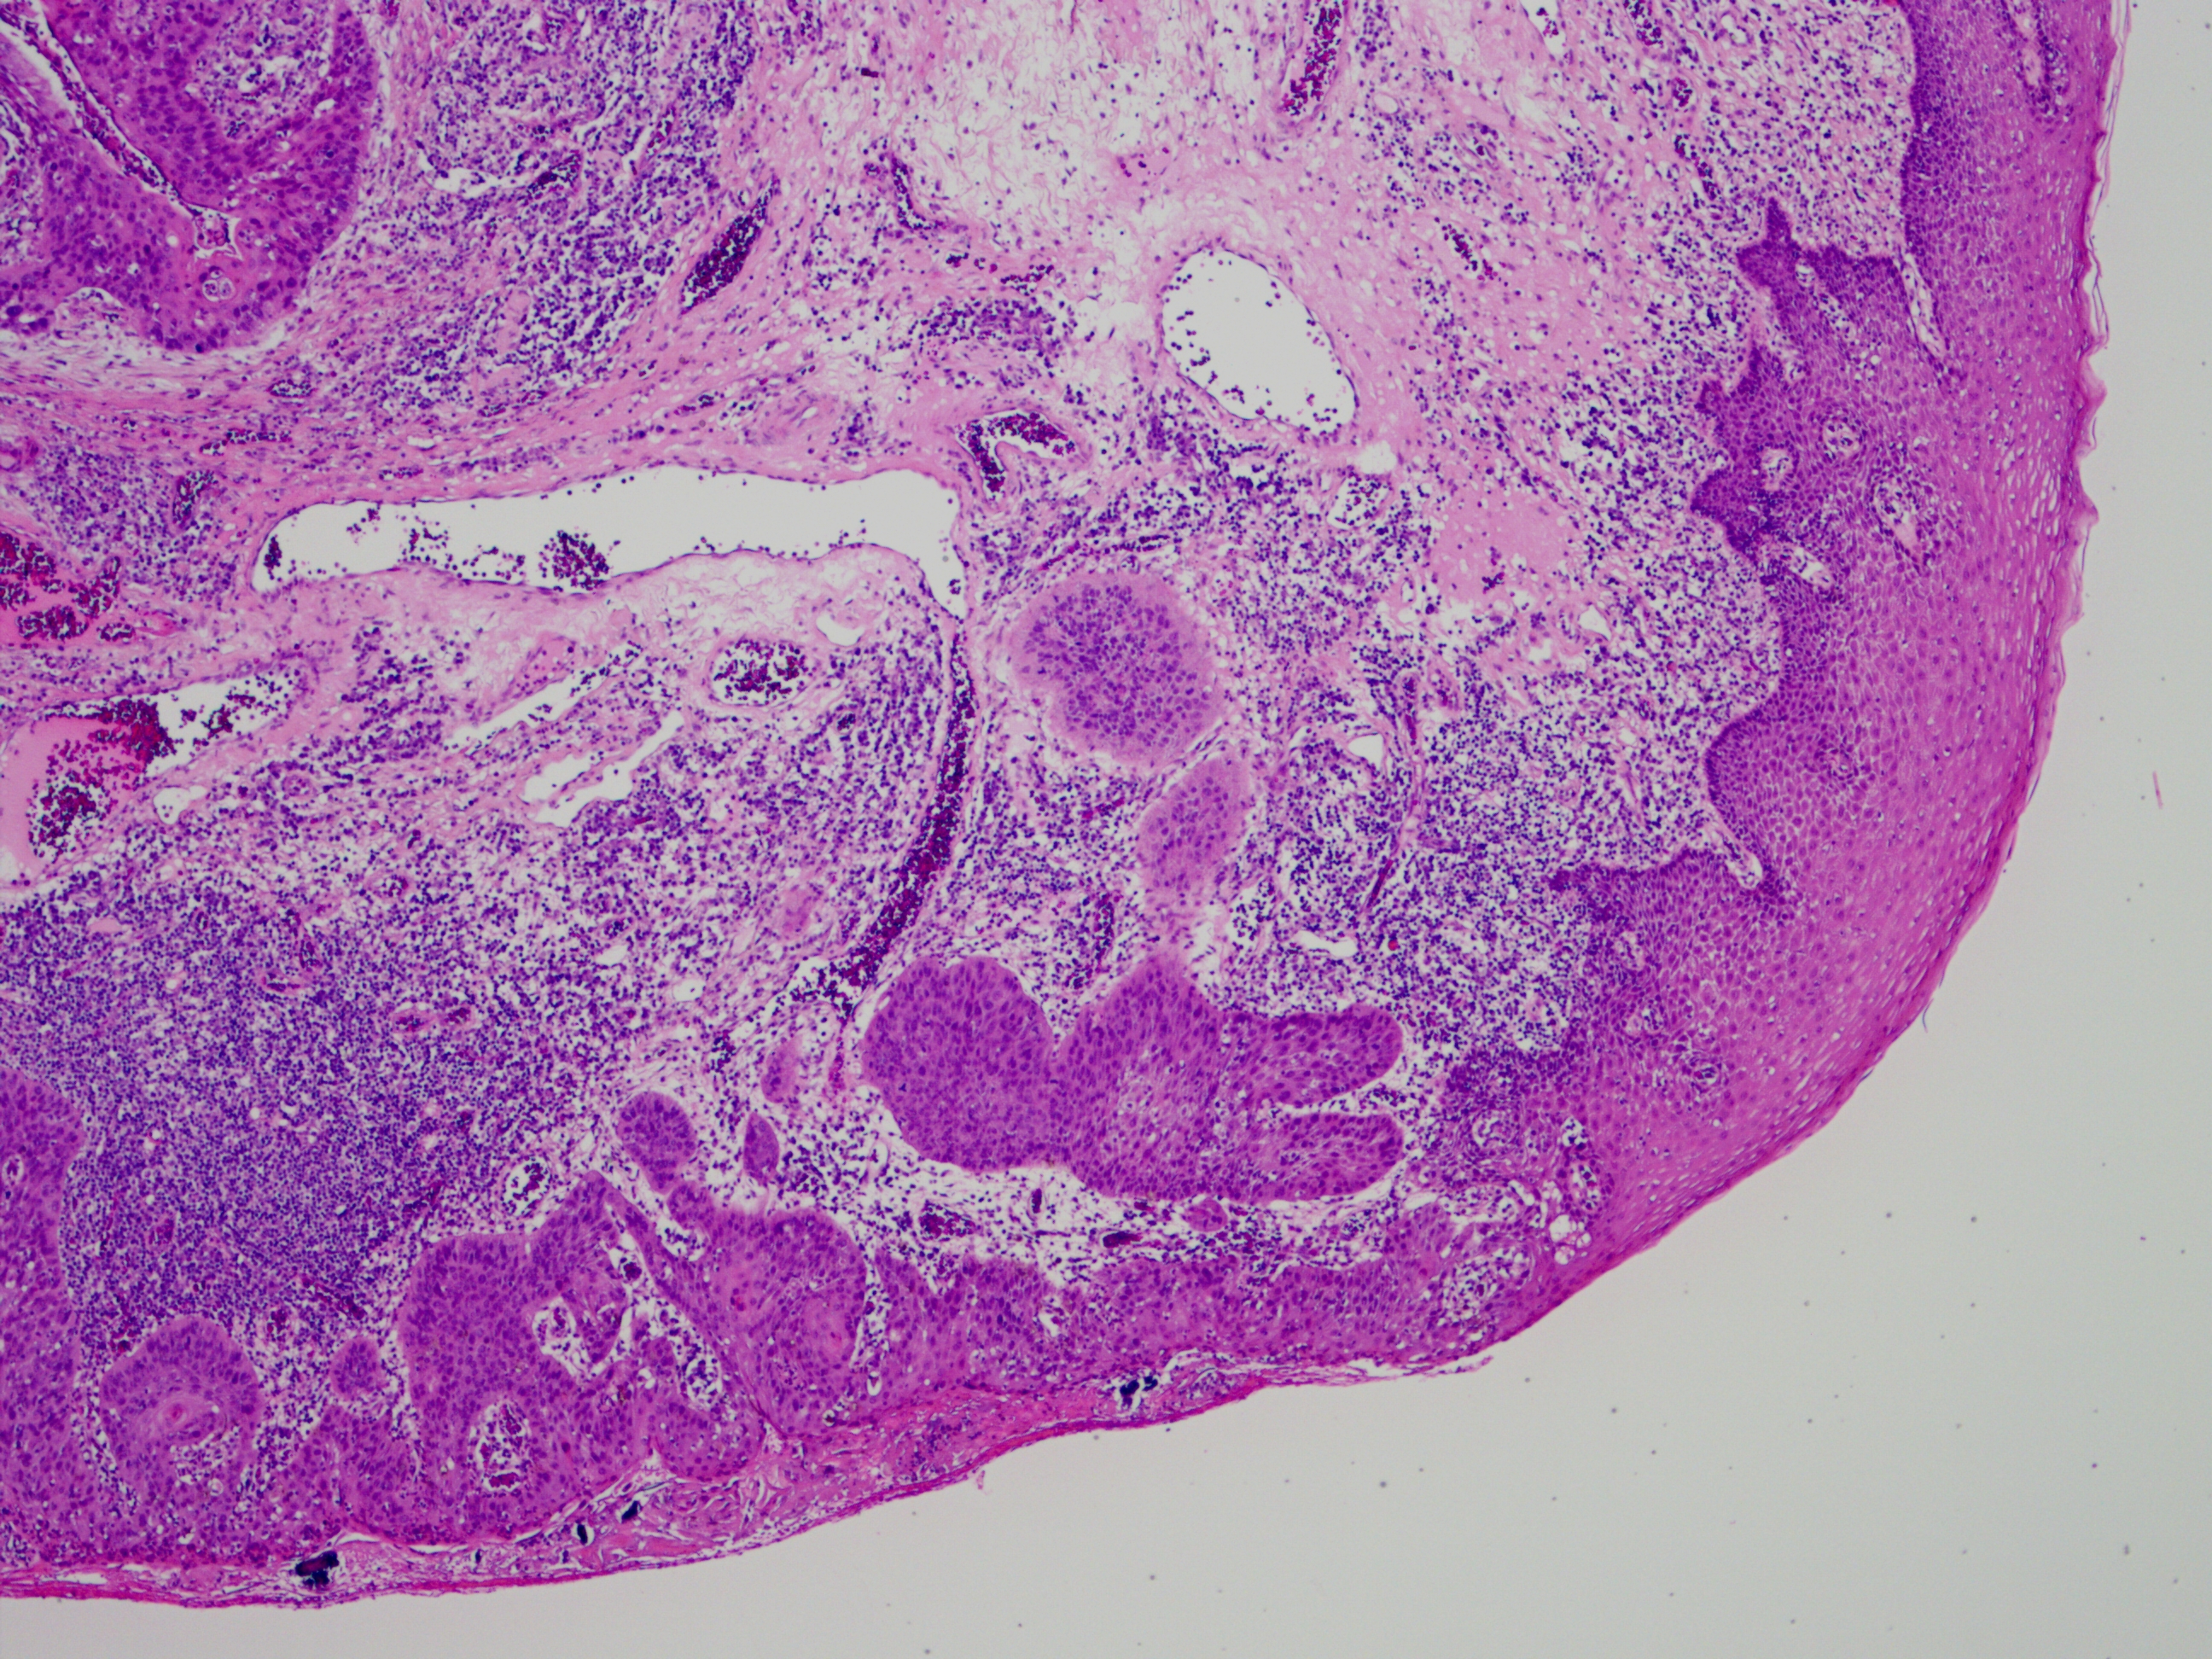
Figure 1. H&E, original magnification ×40.
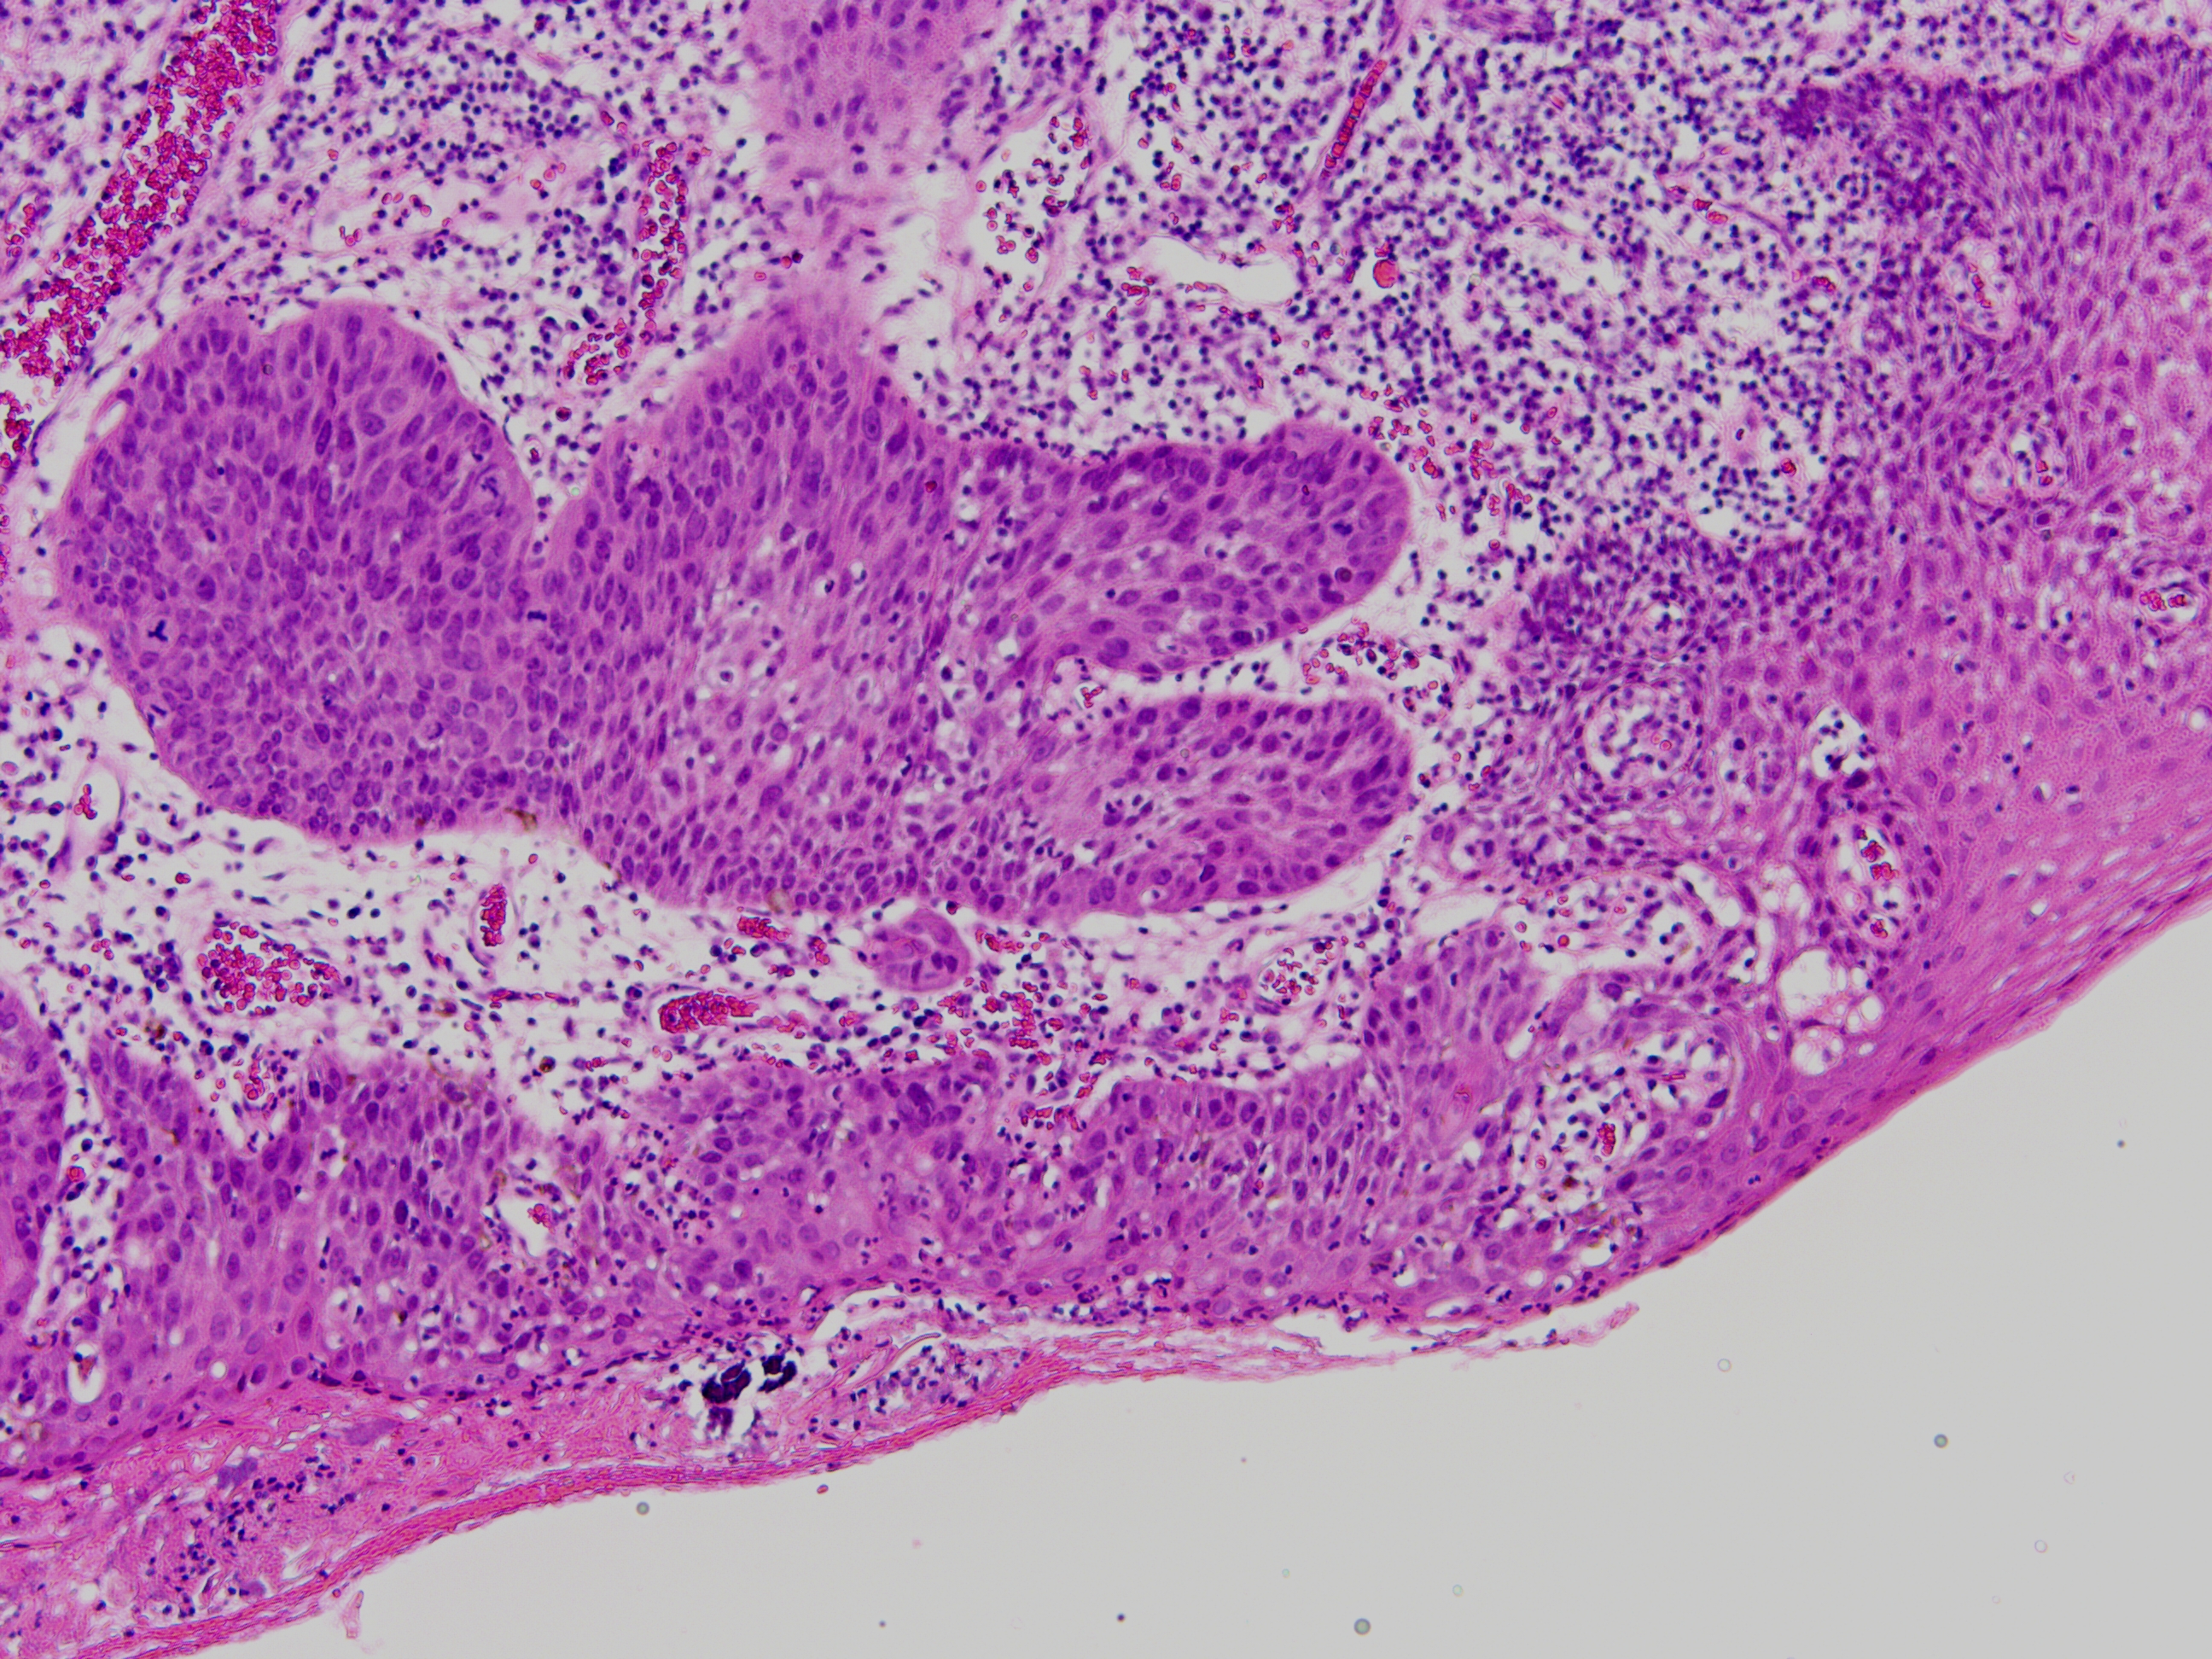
Figure 2. H&E, original magnification ×100.
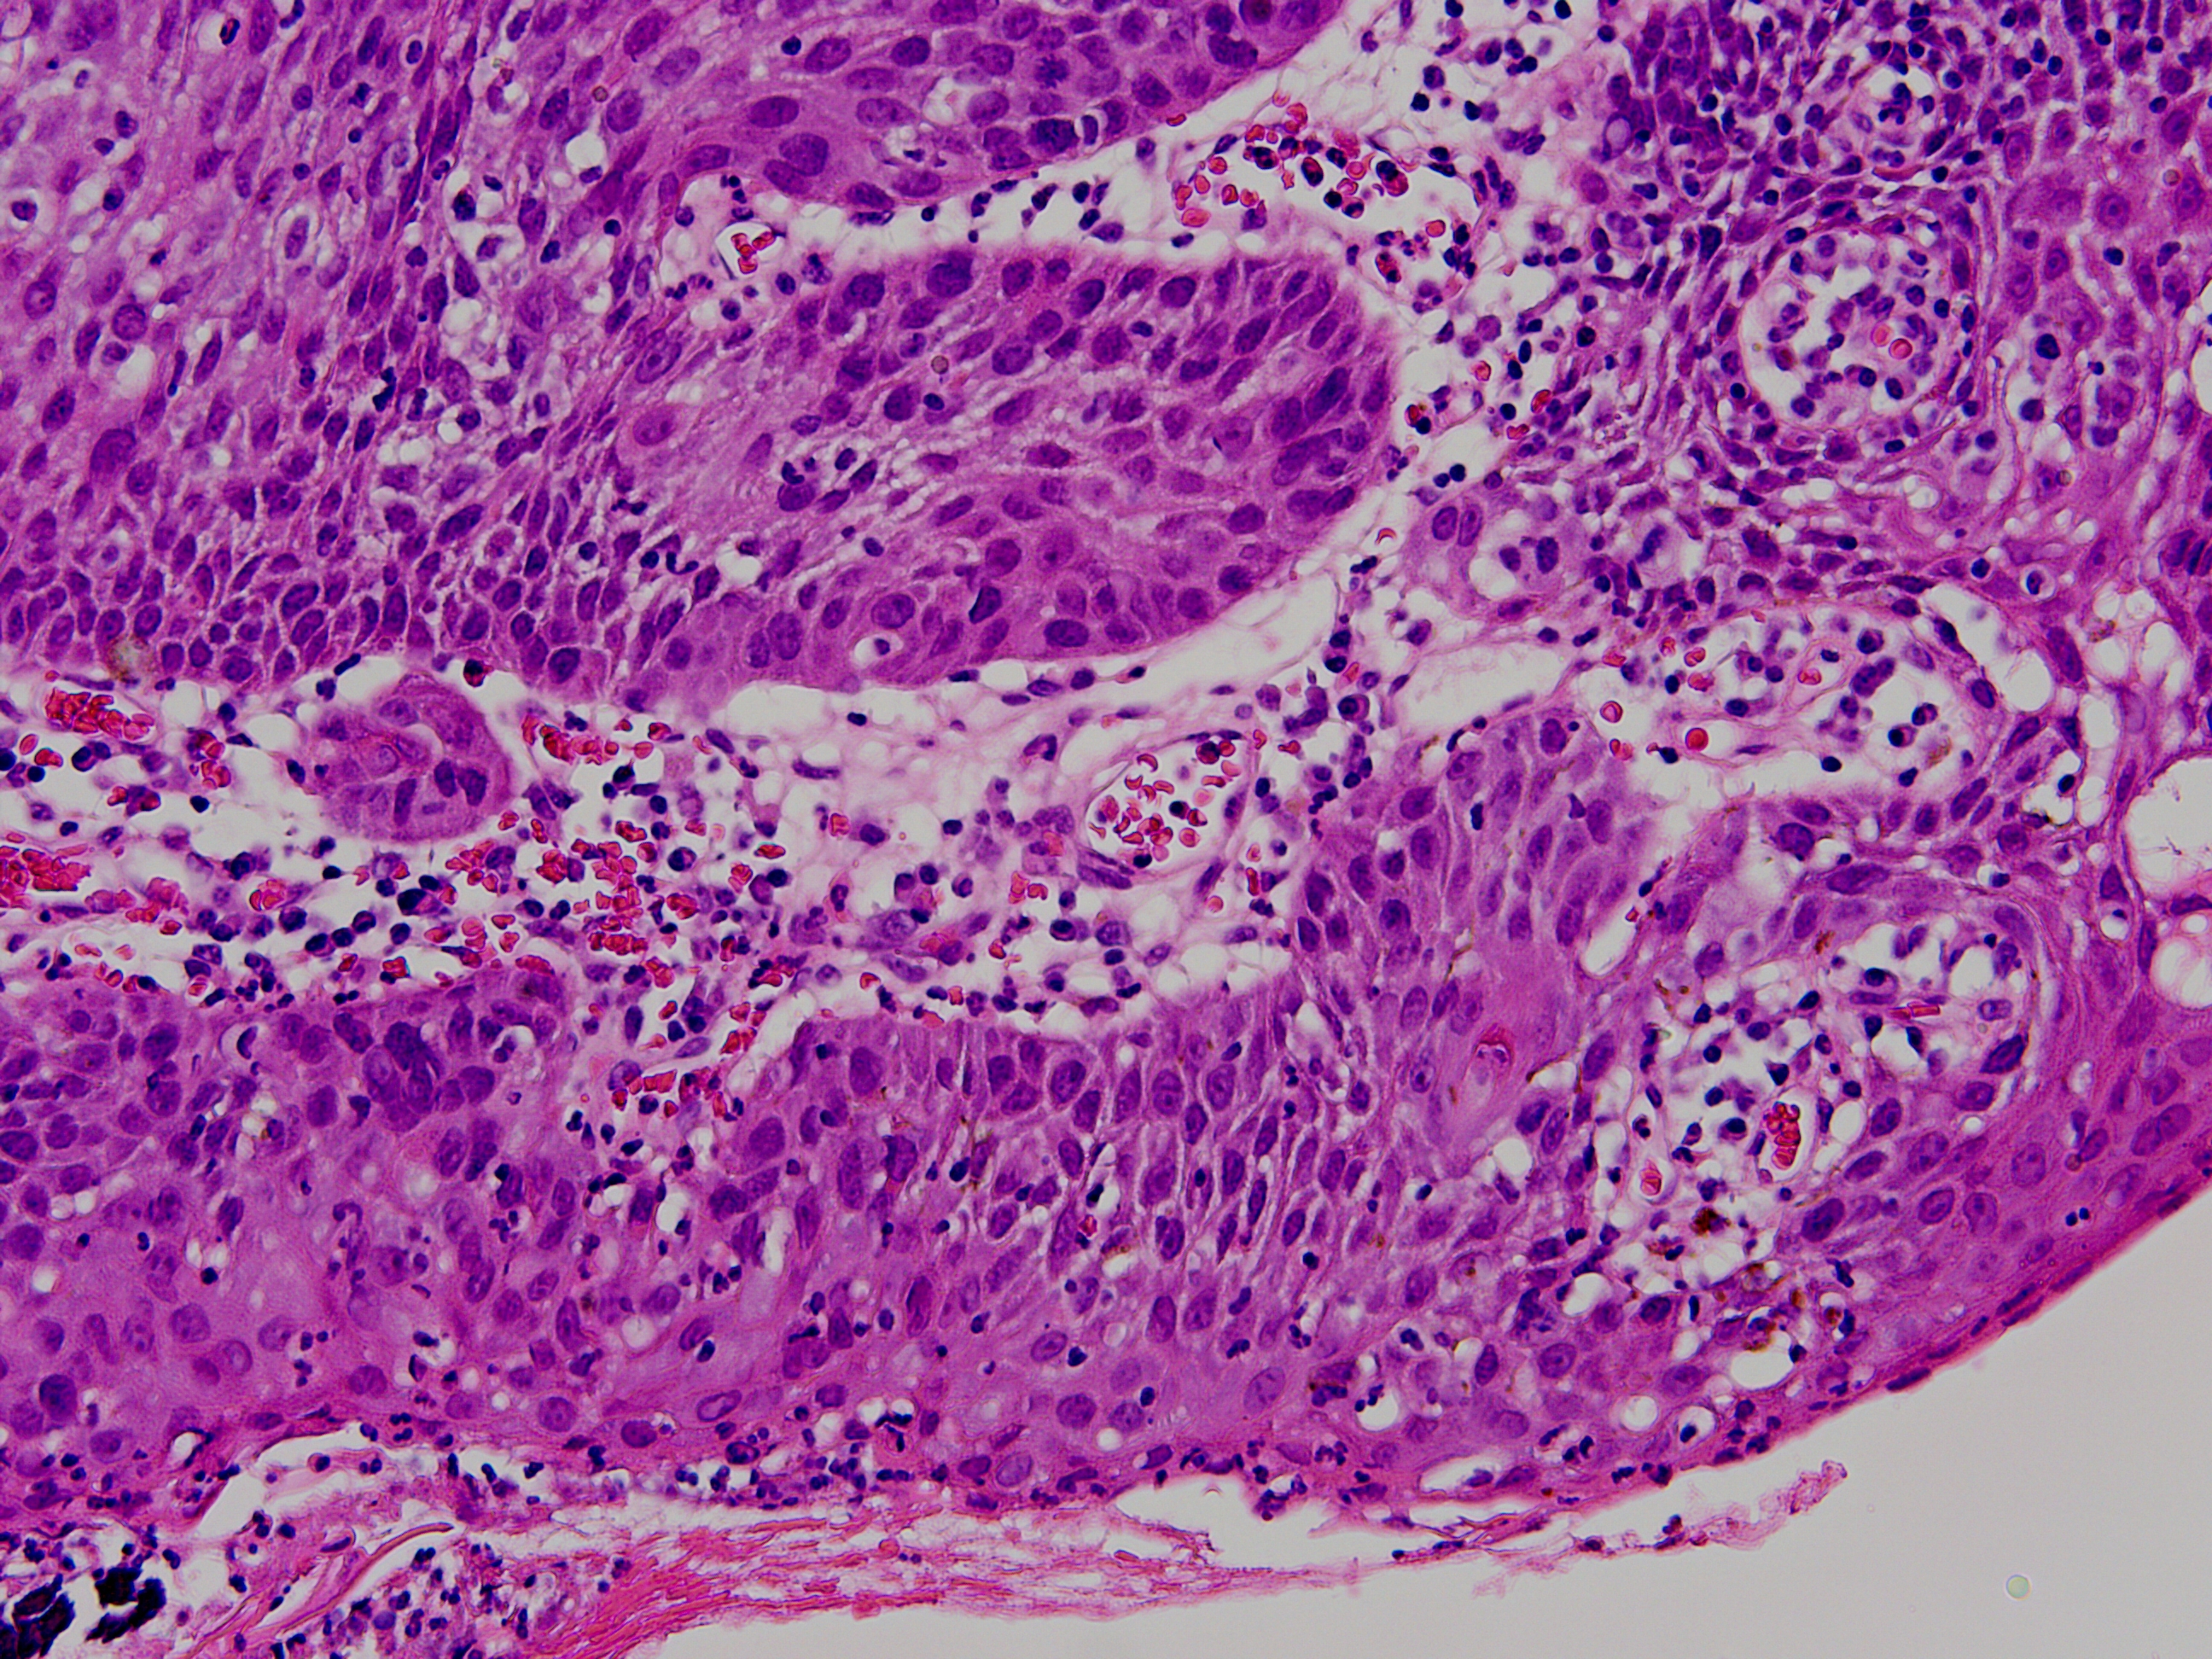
Figure 3. H&E, original magnification ×200.
Three microscope photos: a lesion removed from the gingiva or jaw, stained with H&E, showing the lesion.
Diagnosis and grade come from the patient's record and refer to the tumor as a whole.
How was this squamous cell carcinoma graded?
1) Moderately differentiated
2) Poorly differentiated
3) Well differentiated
Answer: 1) Moderately differentiated.